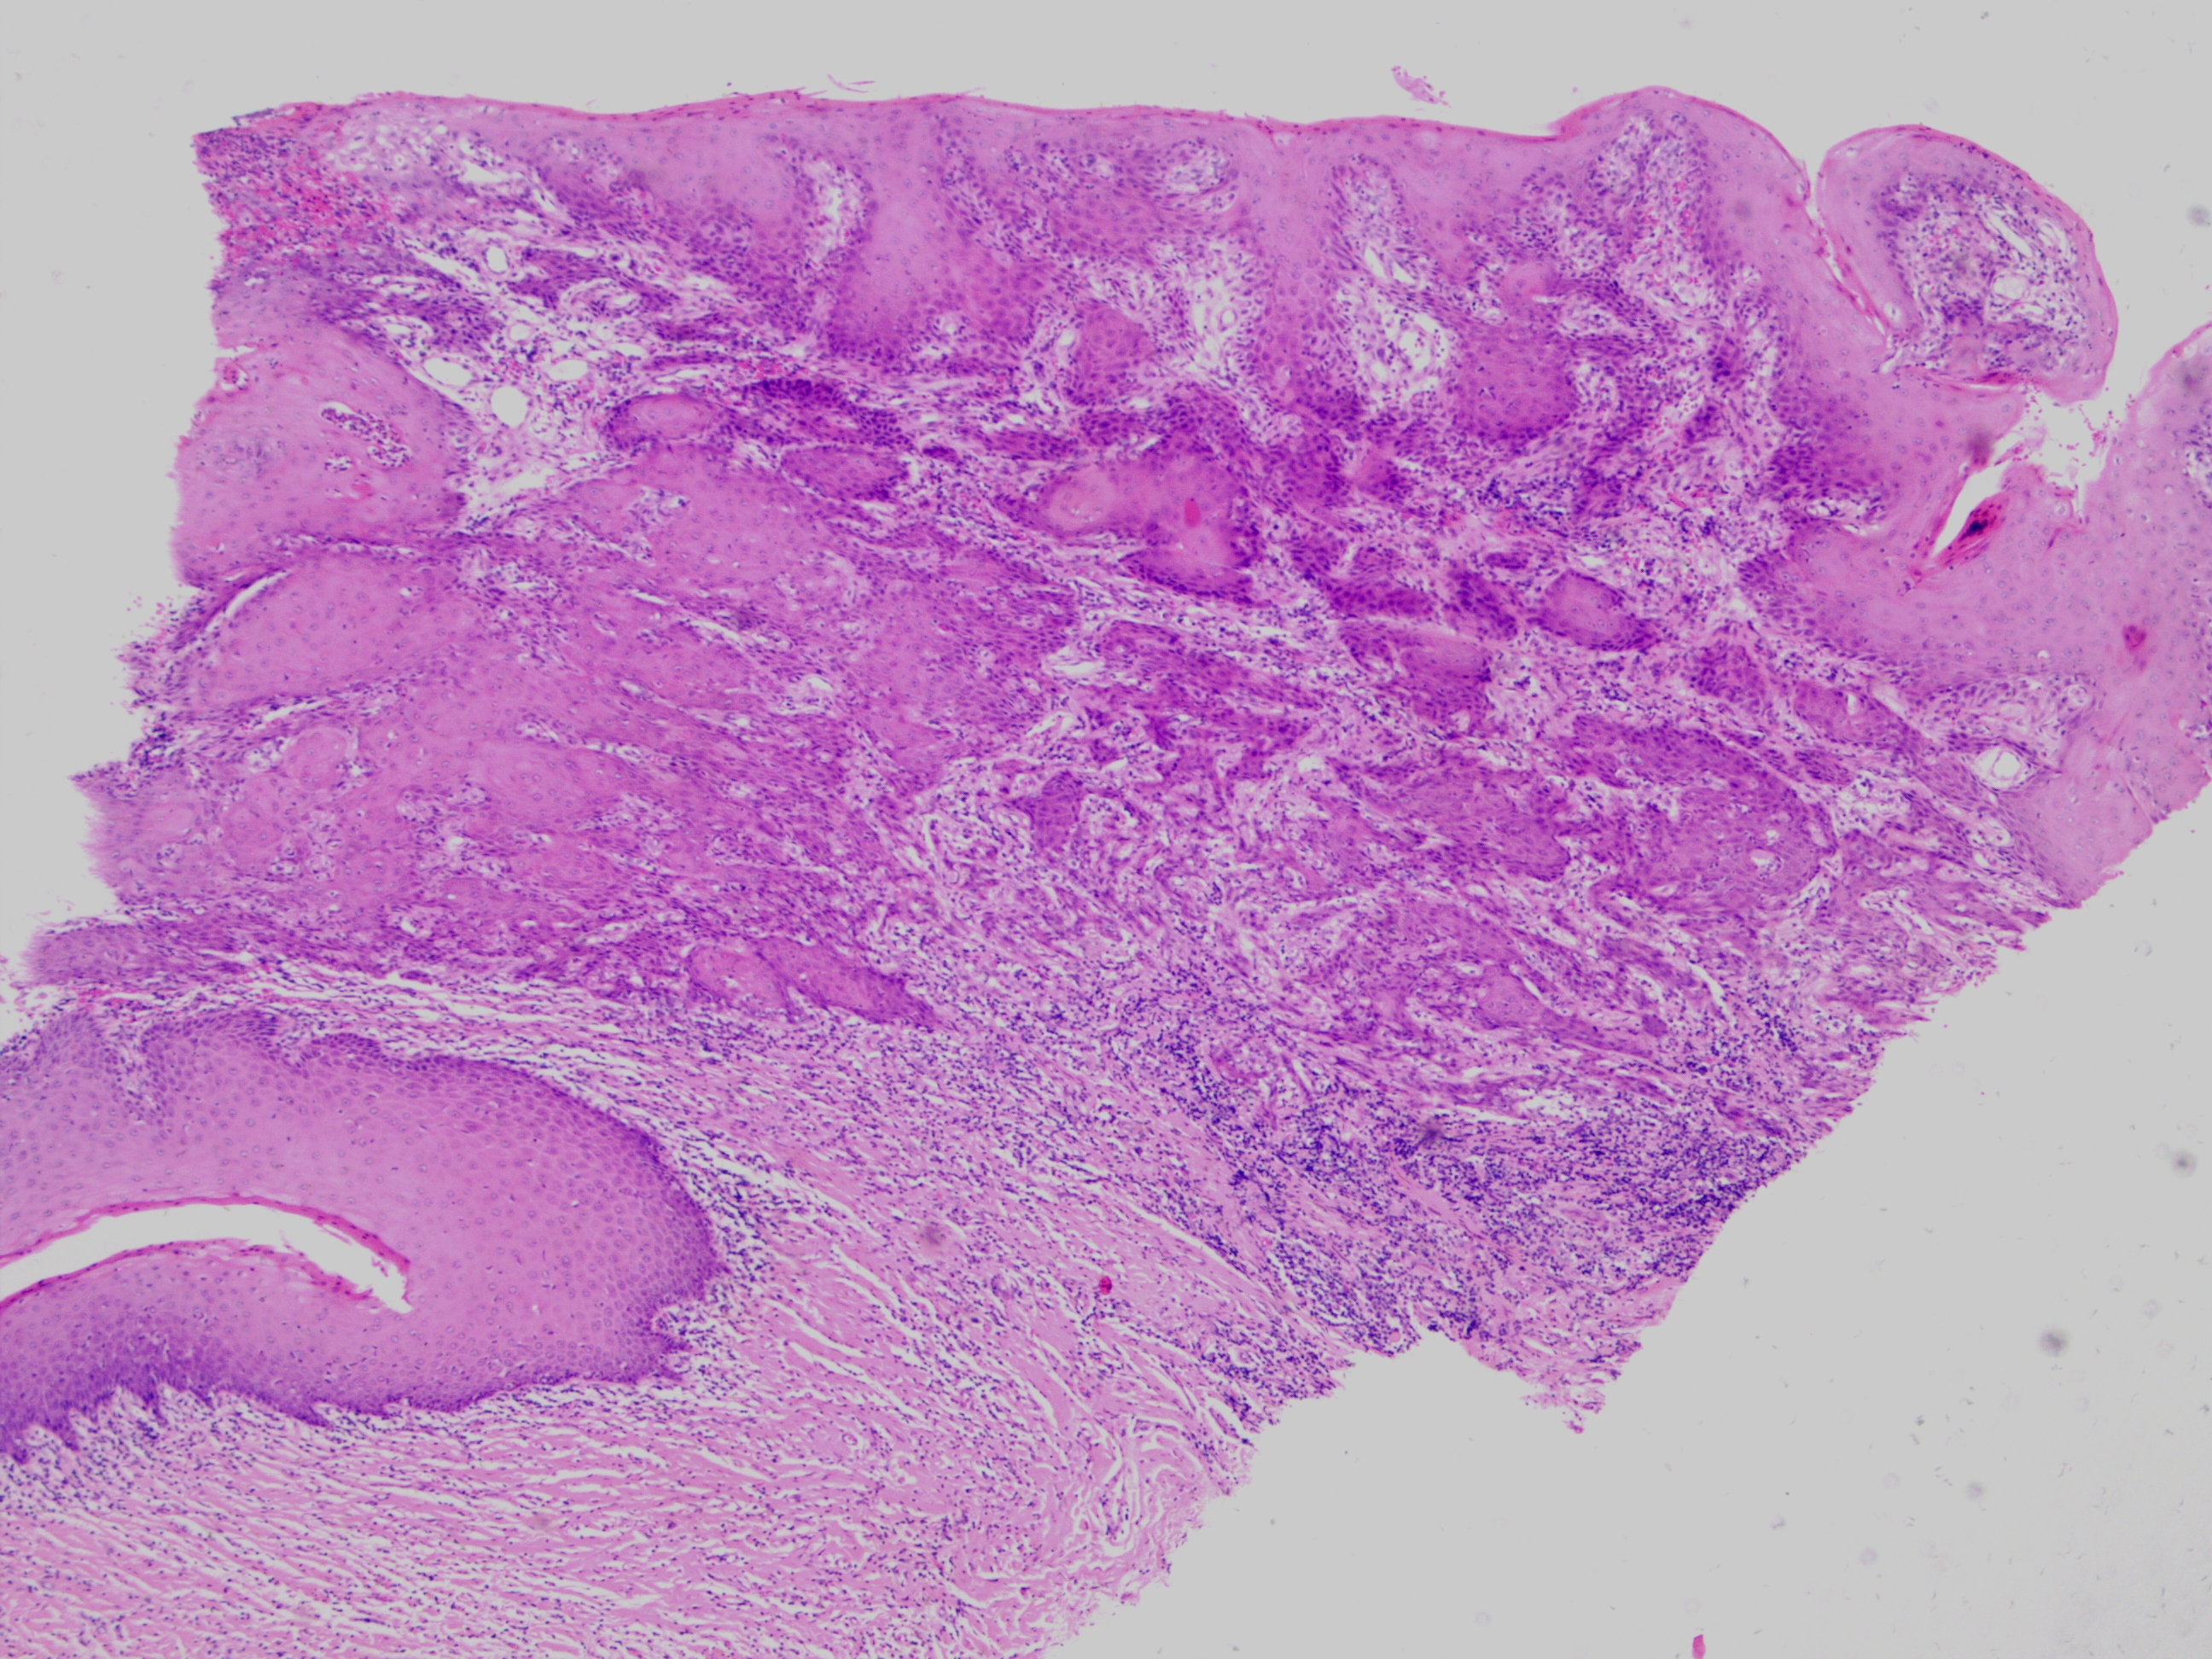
Figure 1. H&E, 4x objective.
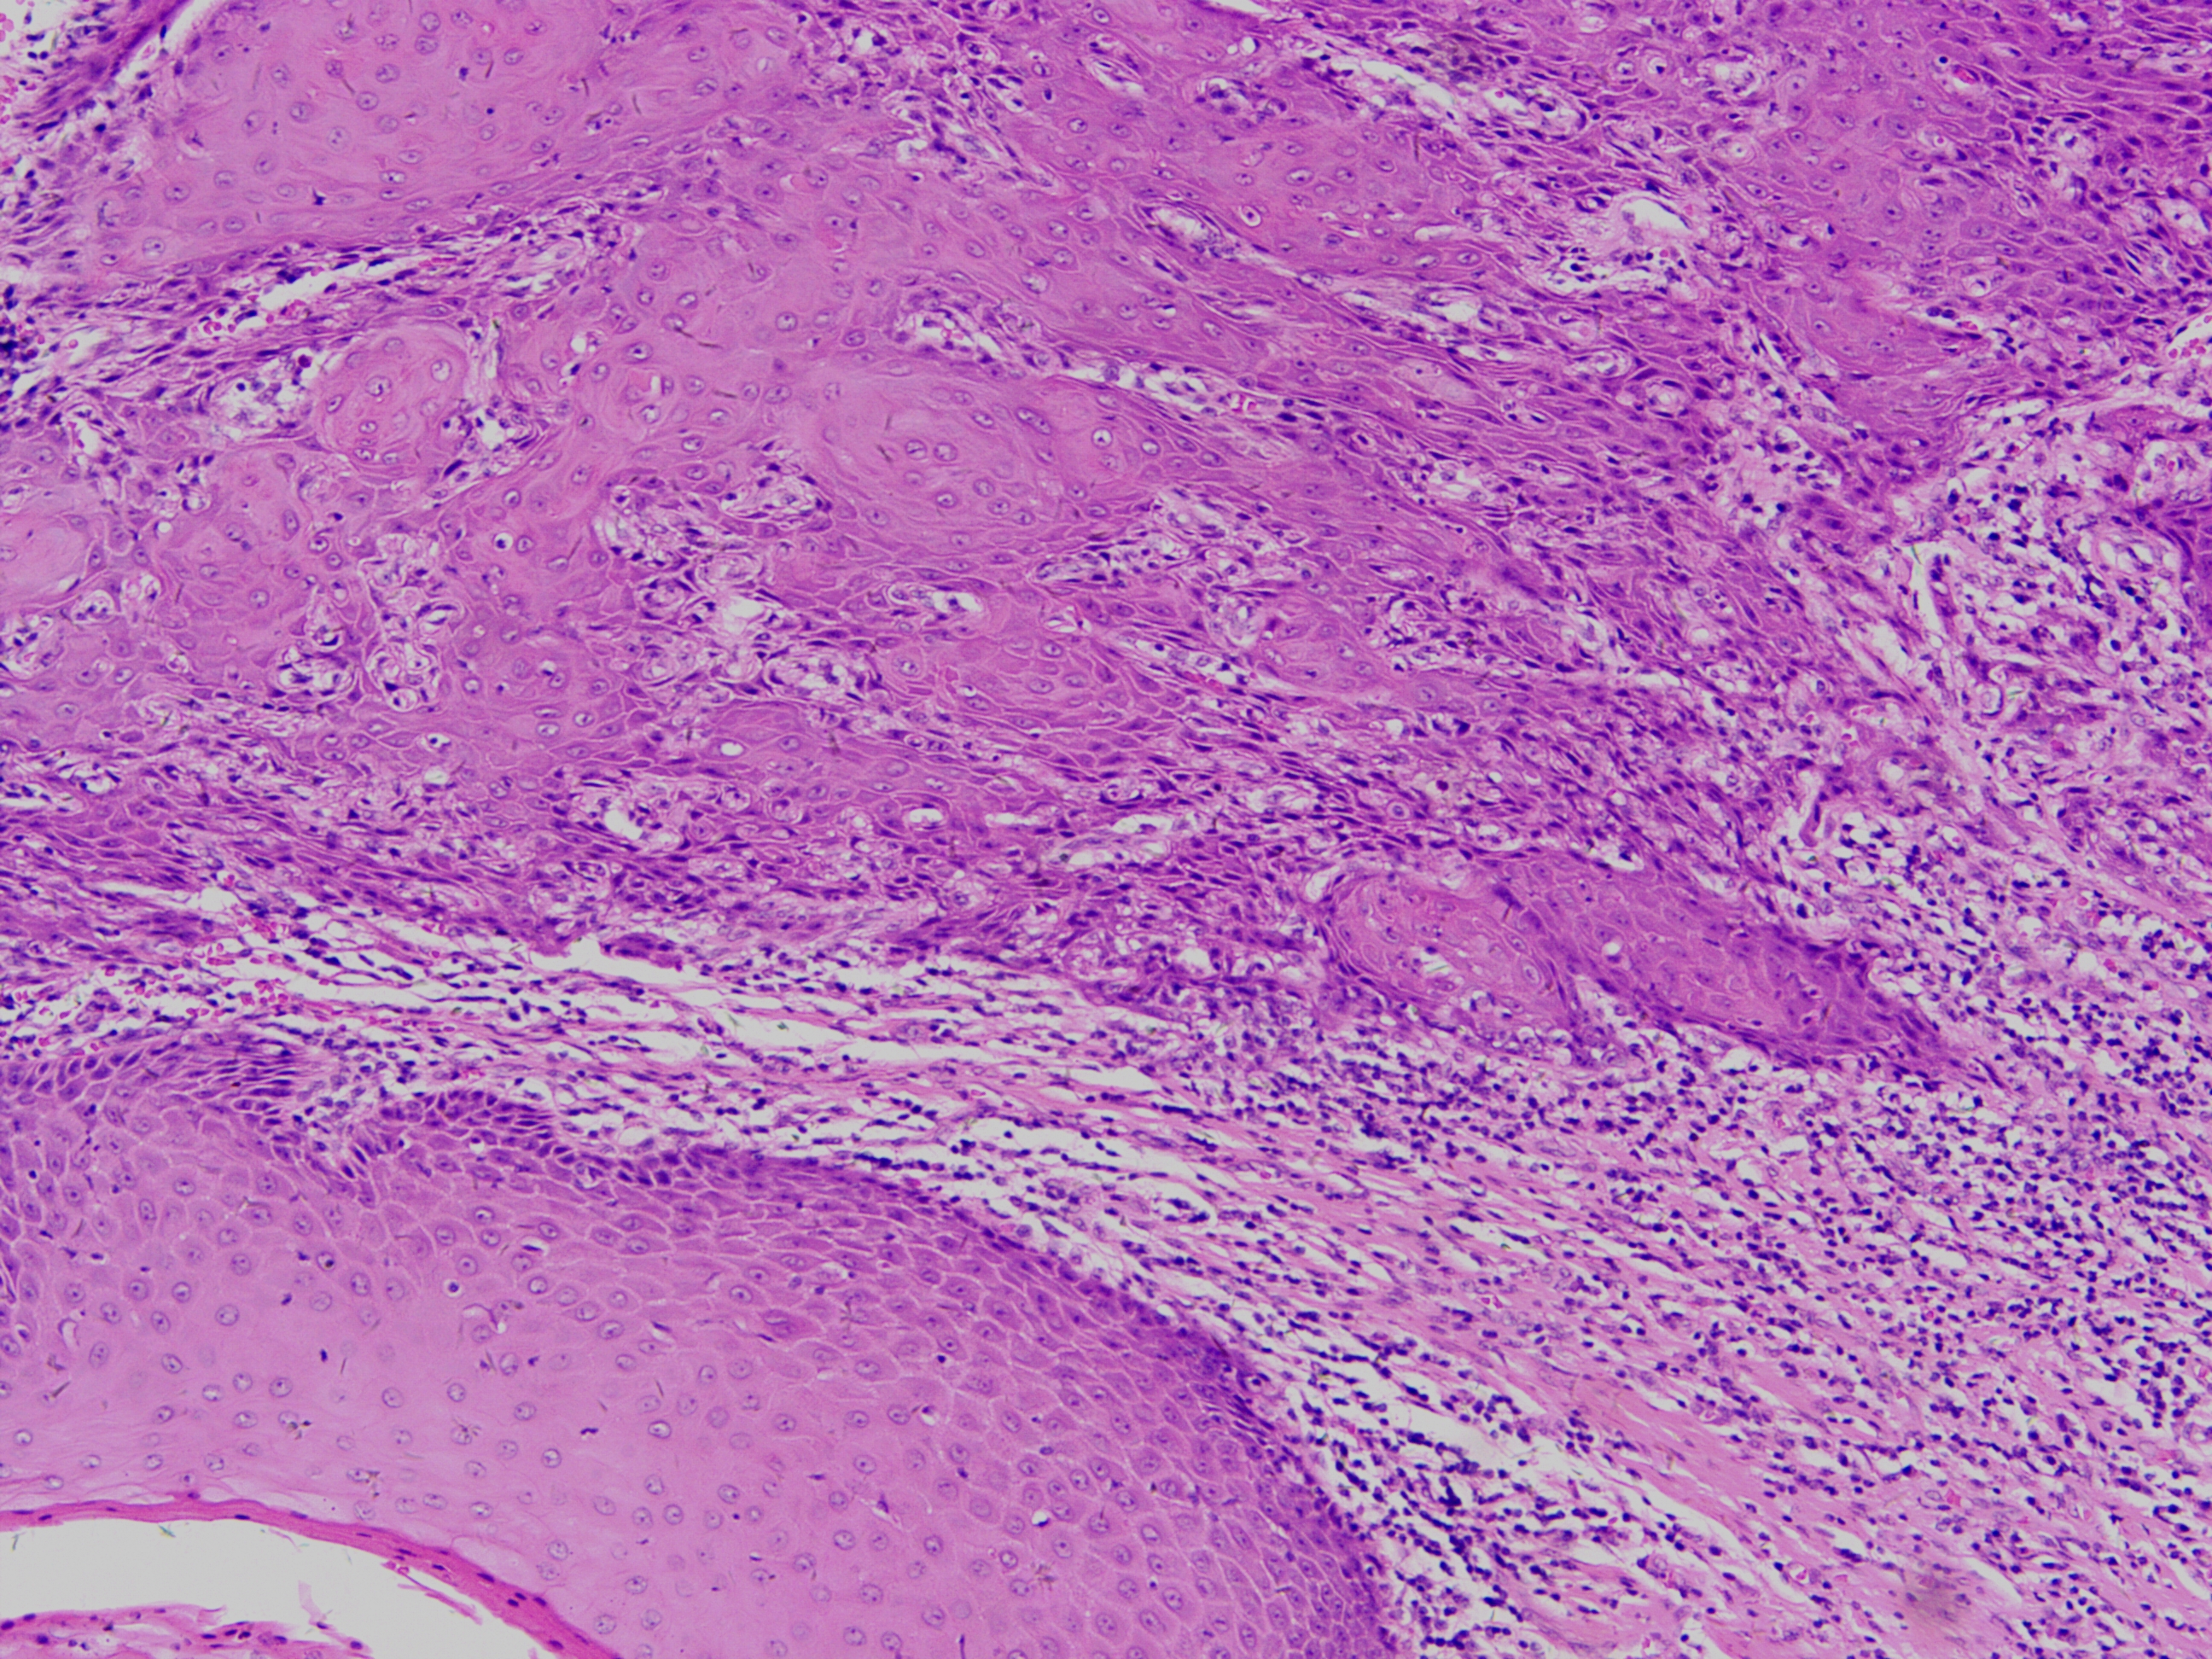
Figure 2. H&E, 10x objective.
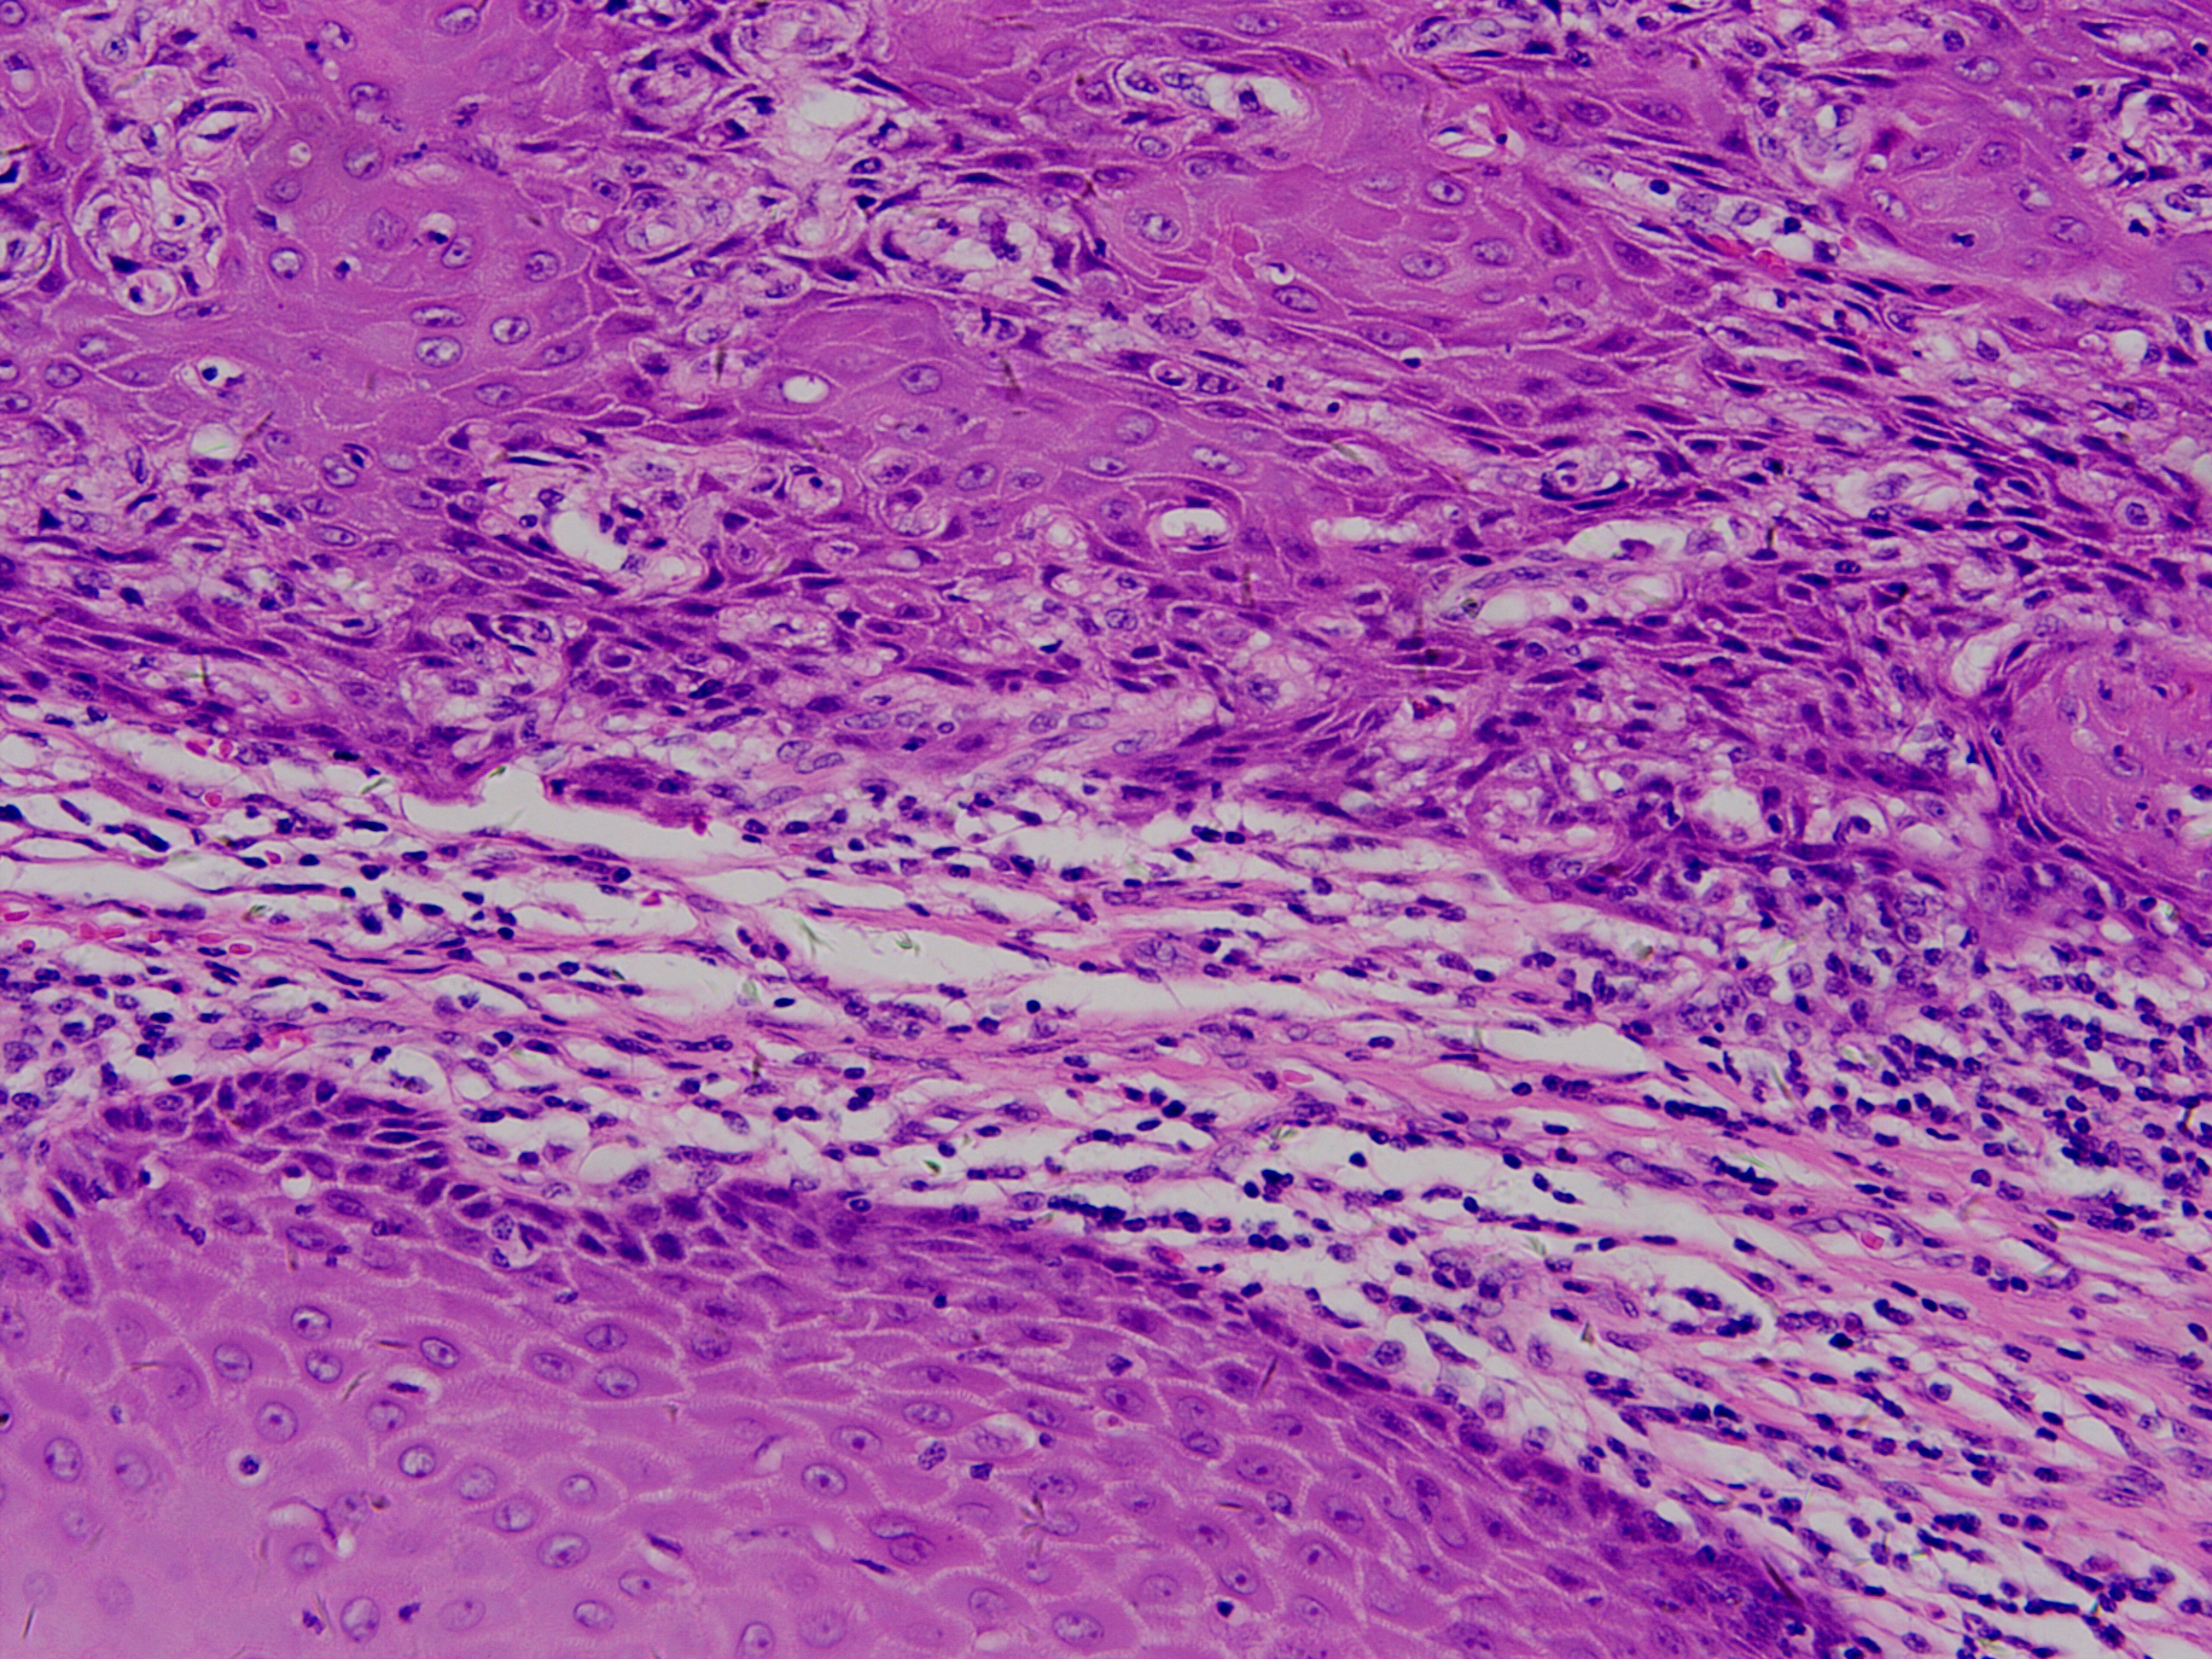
Figure 3. H&E, 20x objective.
H&E-stained tissue from a patient who had surgery for a lesion of the gingiva or jaw. The photos show the tumor.
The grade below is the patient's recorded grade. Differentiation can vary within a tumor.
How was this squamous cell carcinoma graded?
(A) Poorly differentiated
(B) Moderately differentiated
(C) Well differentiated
Well differentiated (option C).